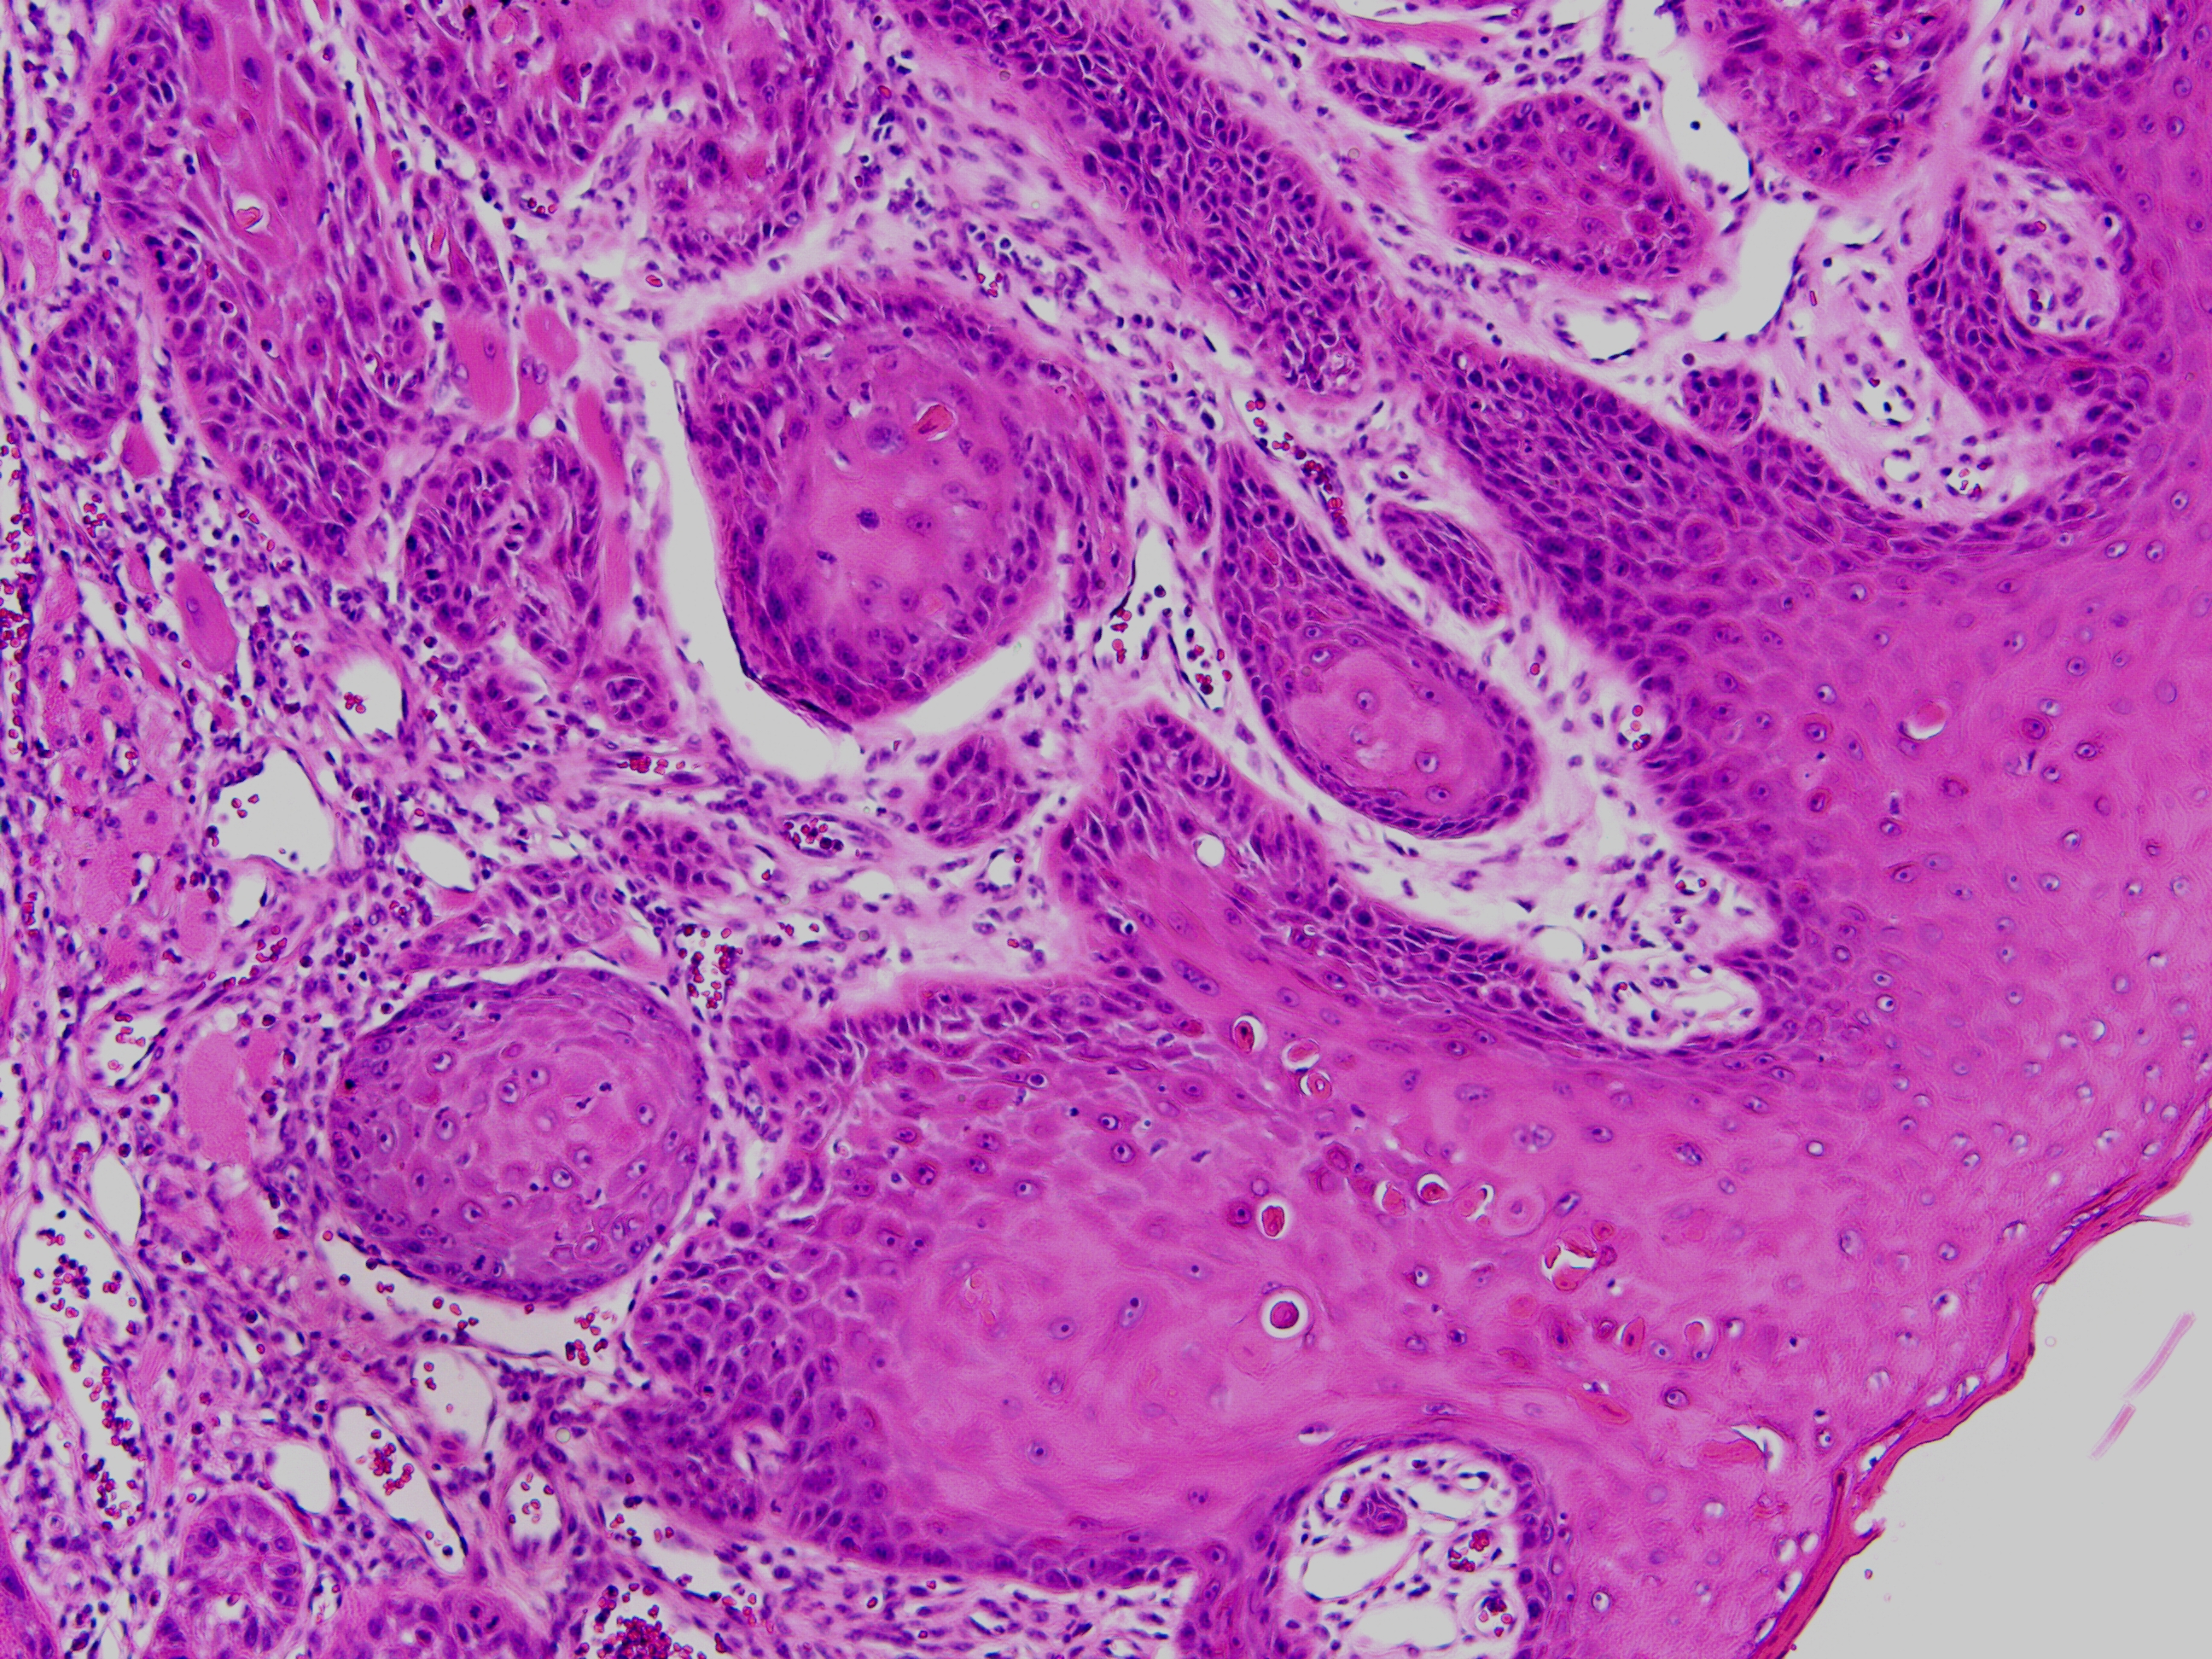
Above: original magnification ×100.
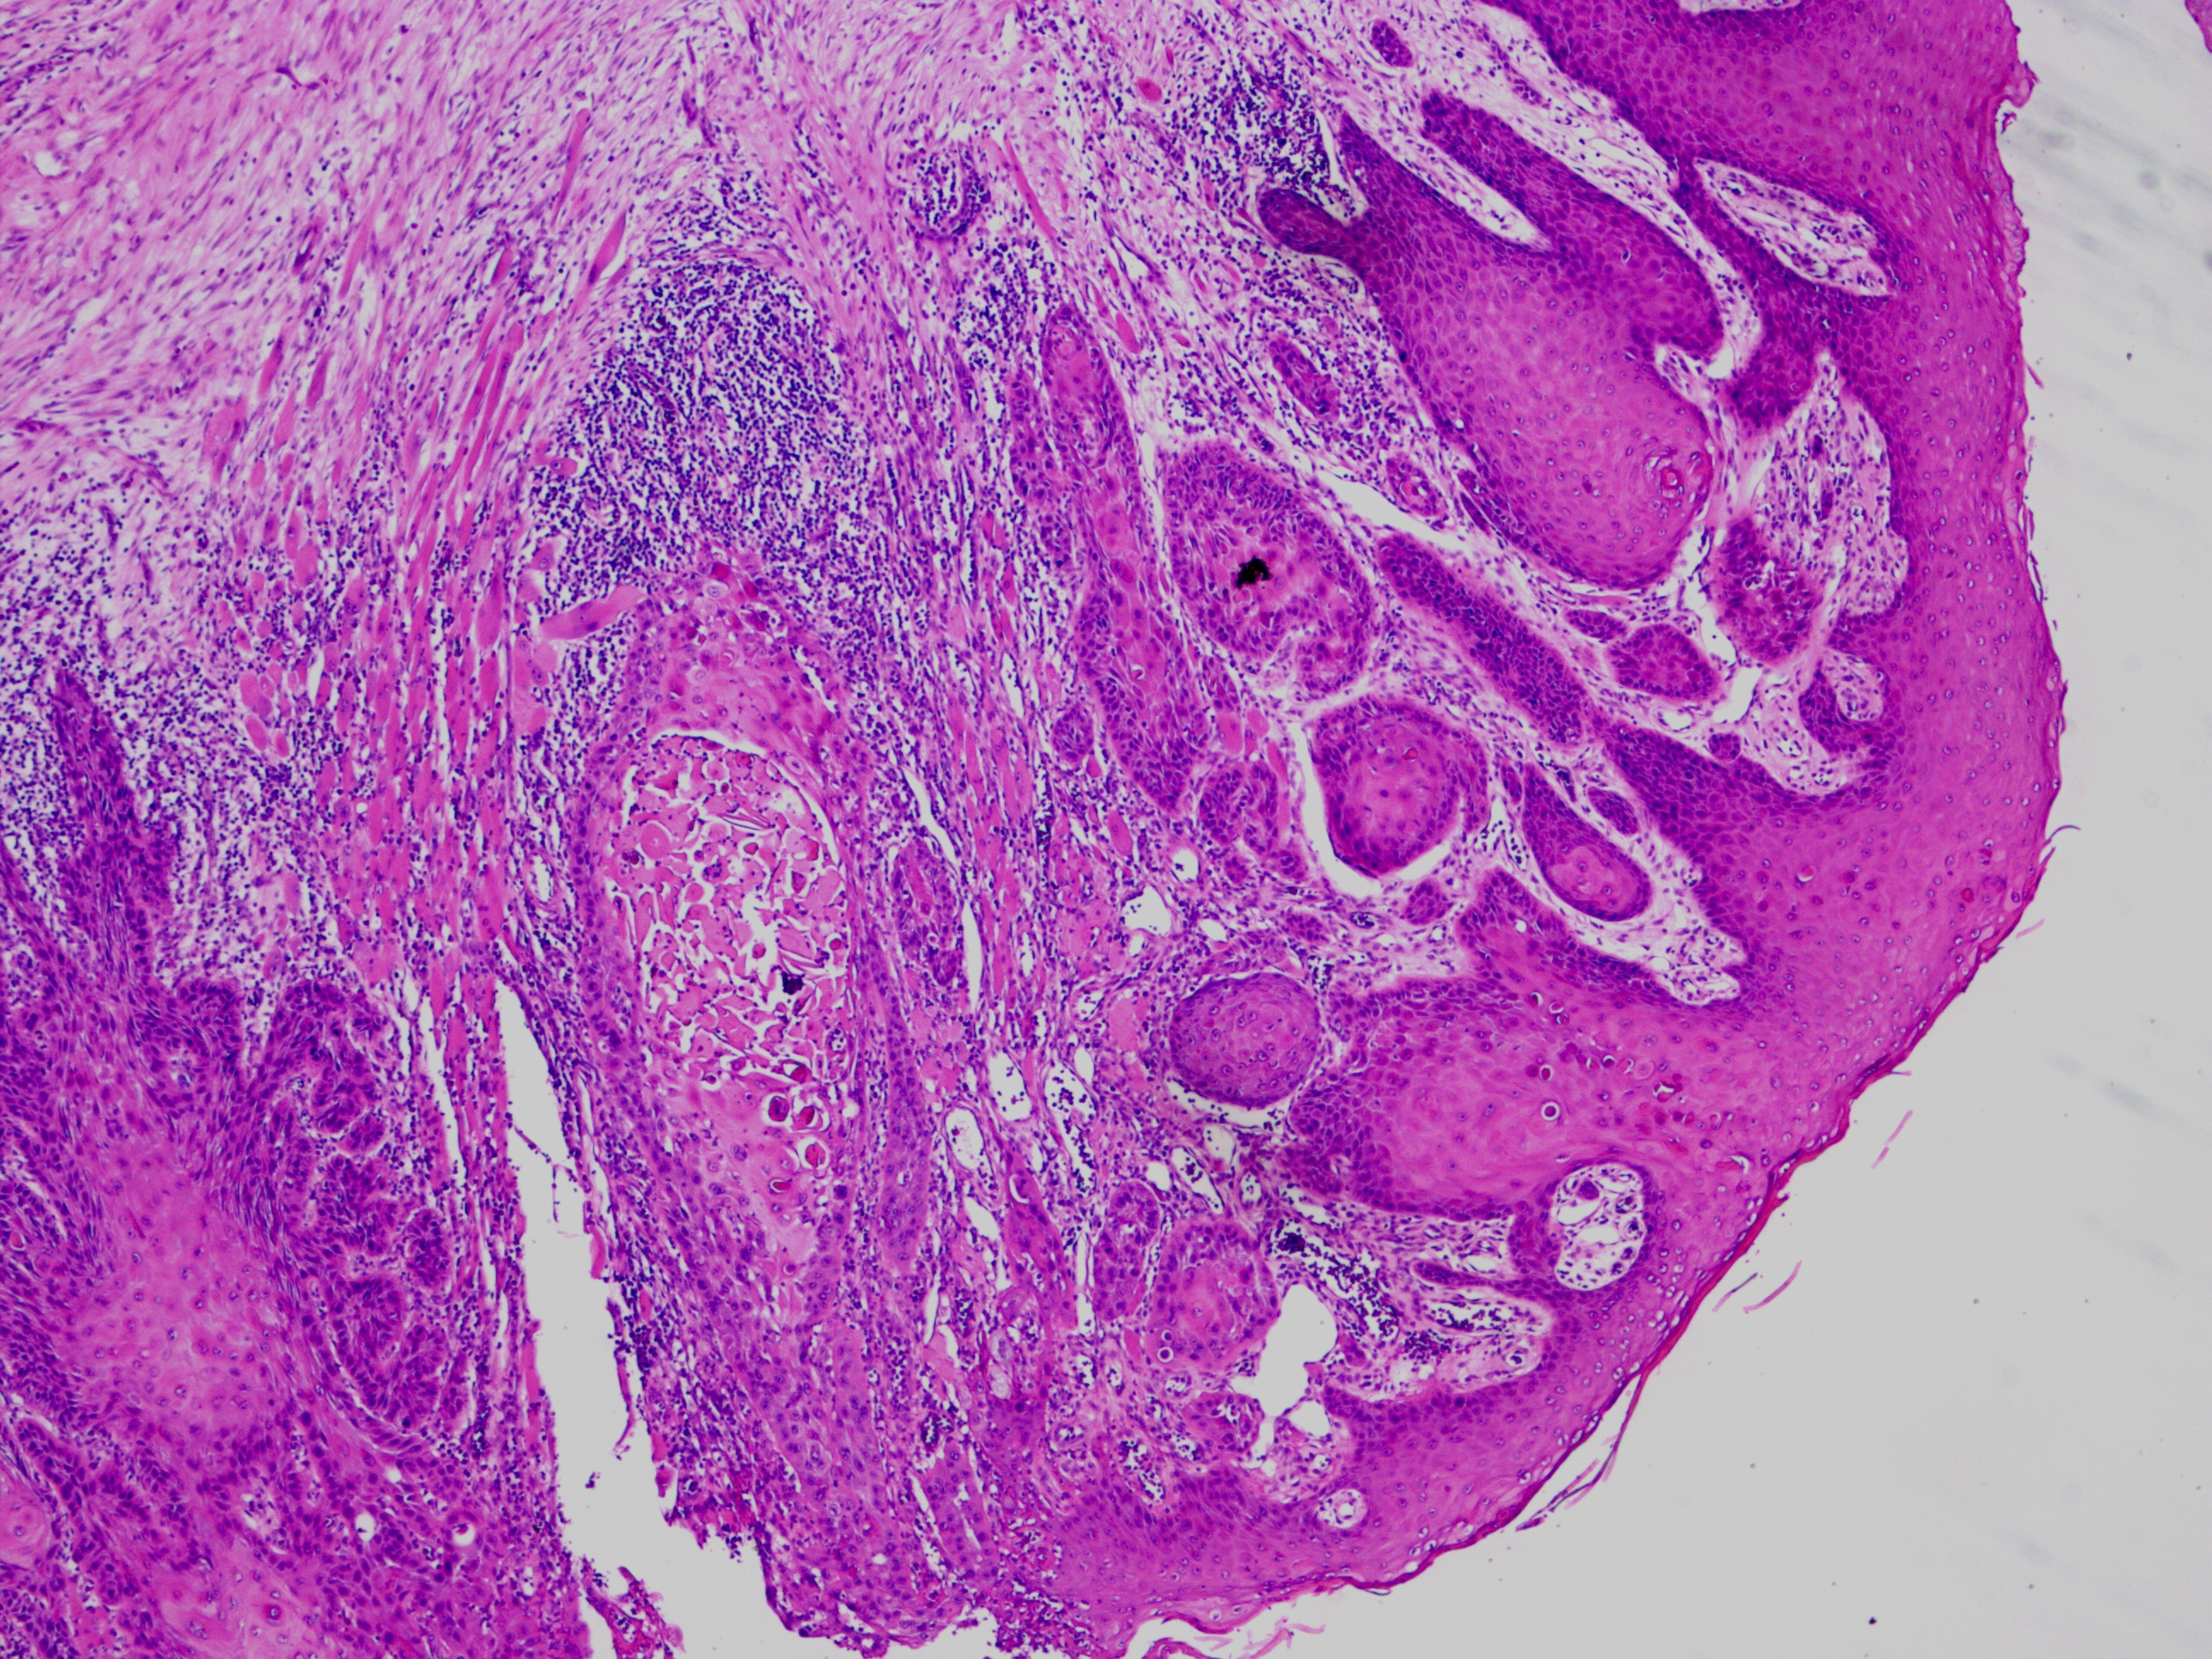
Above: original magnification ×40.
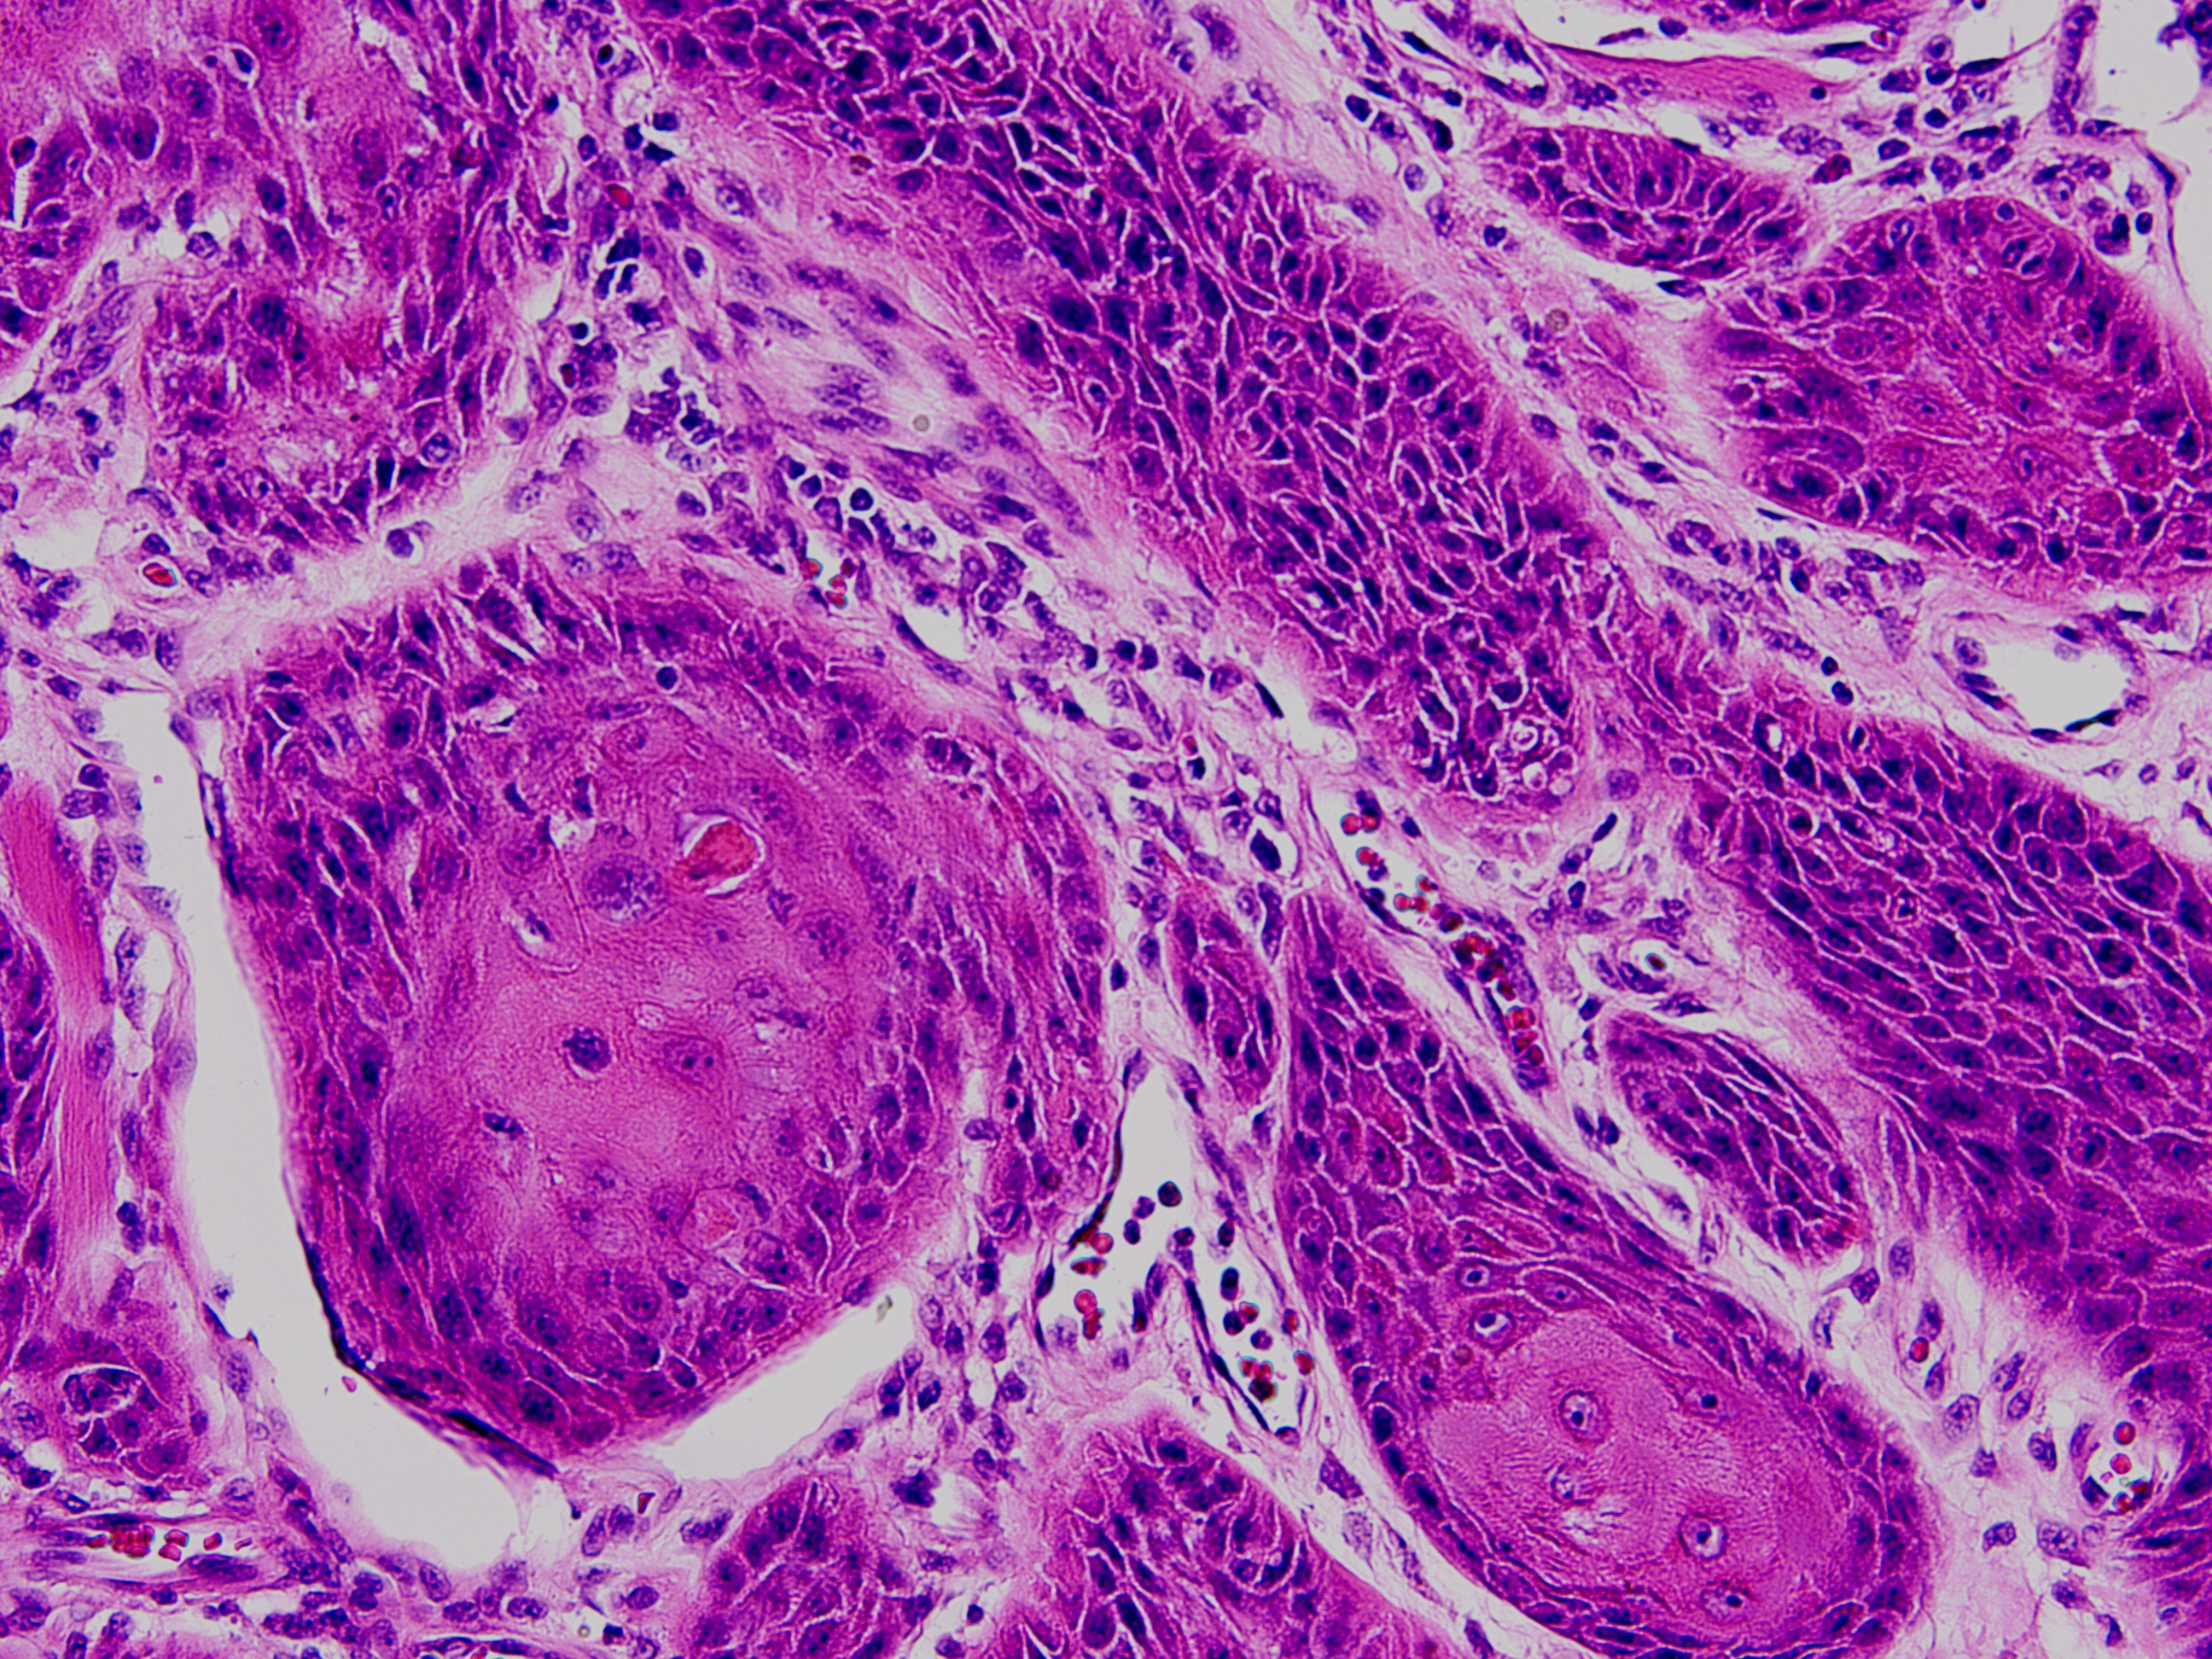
Above: original magnification ×200.
H&E section from the tongue showing the lesion.
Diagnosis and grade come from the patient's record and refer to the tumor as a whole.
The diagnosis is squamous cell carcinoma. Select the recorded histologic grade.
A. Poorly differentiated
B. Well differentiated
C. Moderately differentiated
Answer: C. Moderately differentiated.